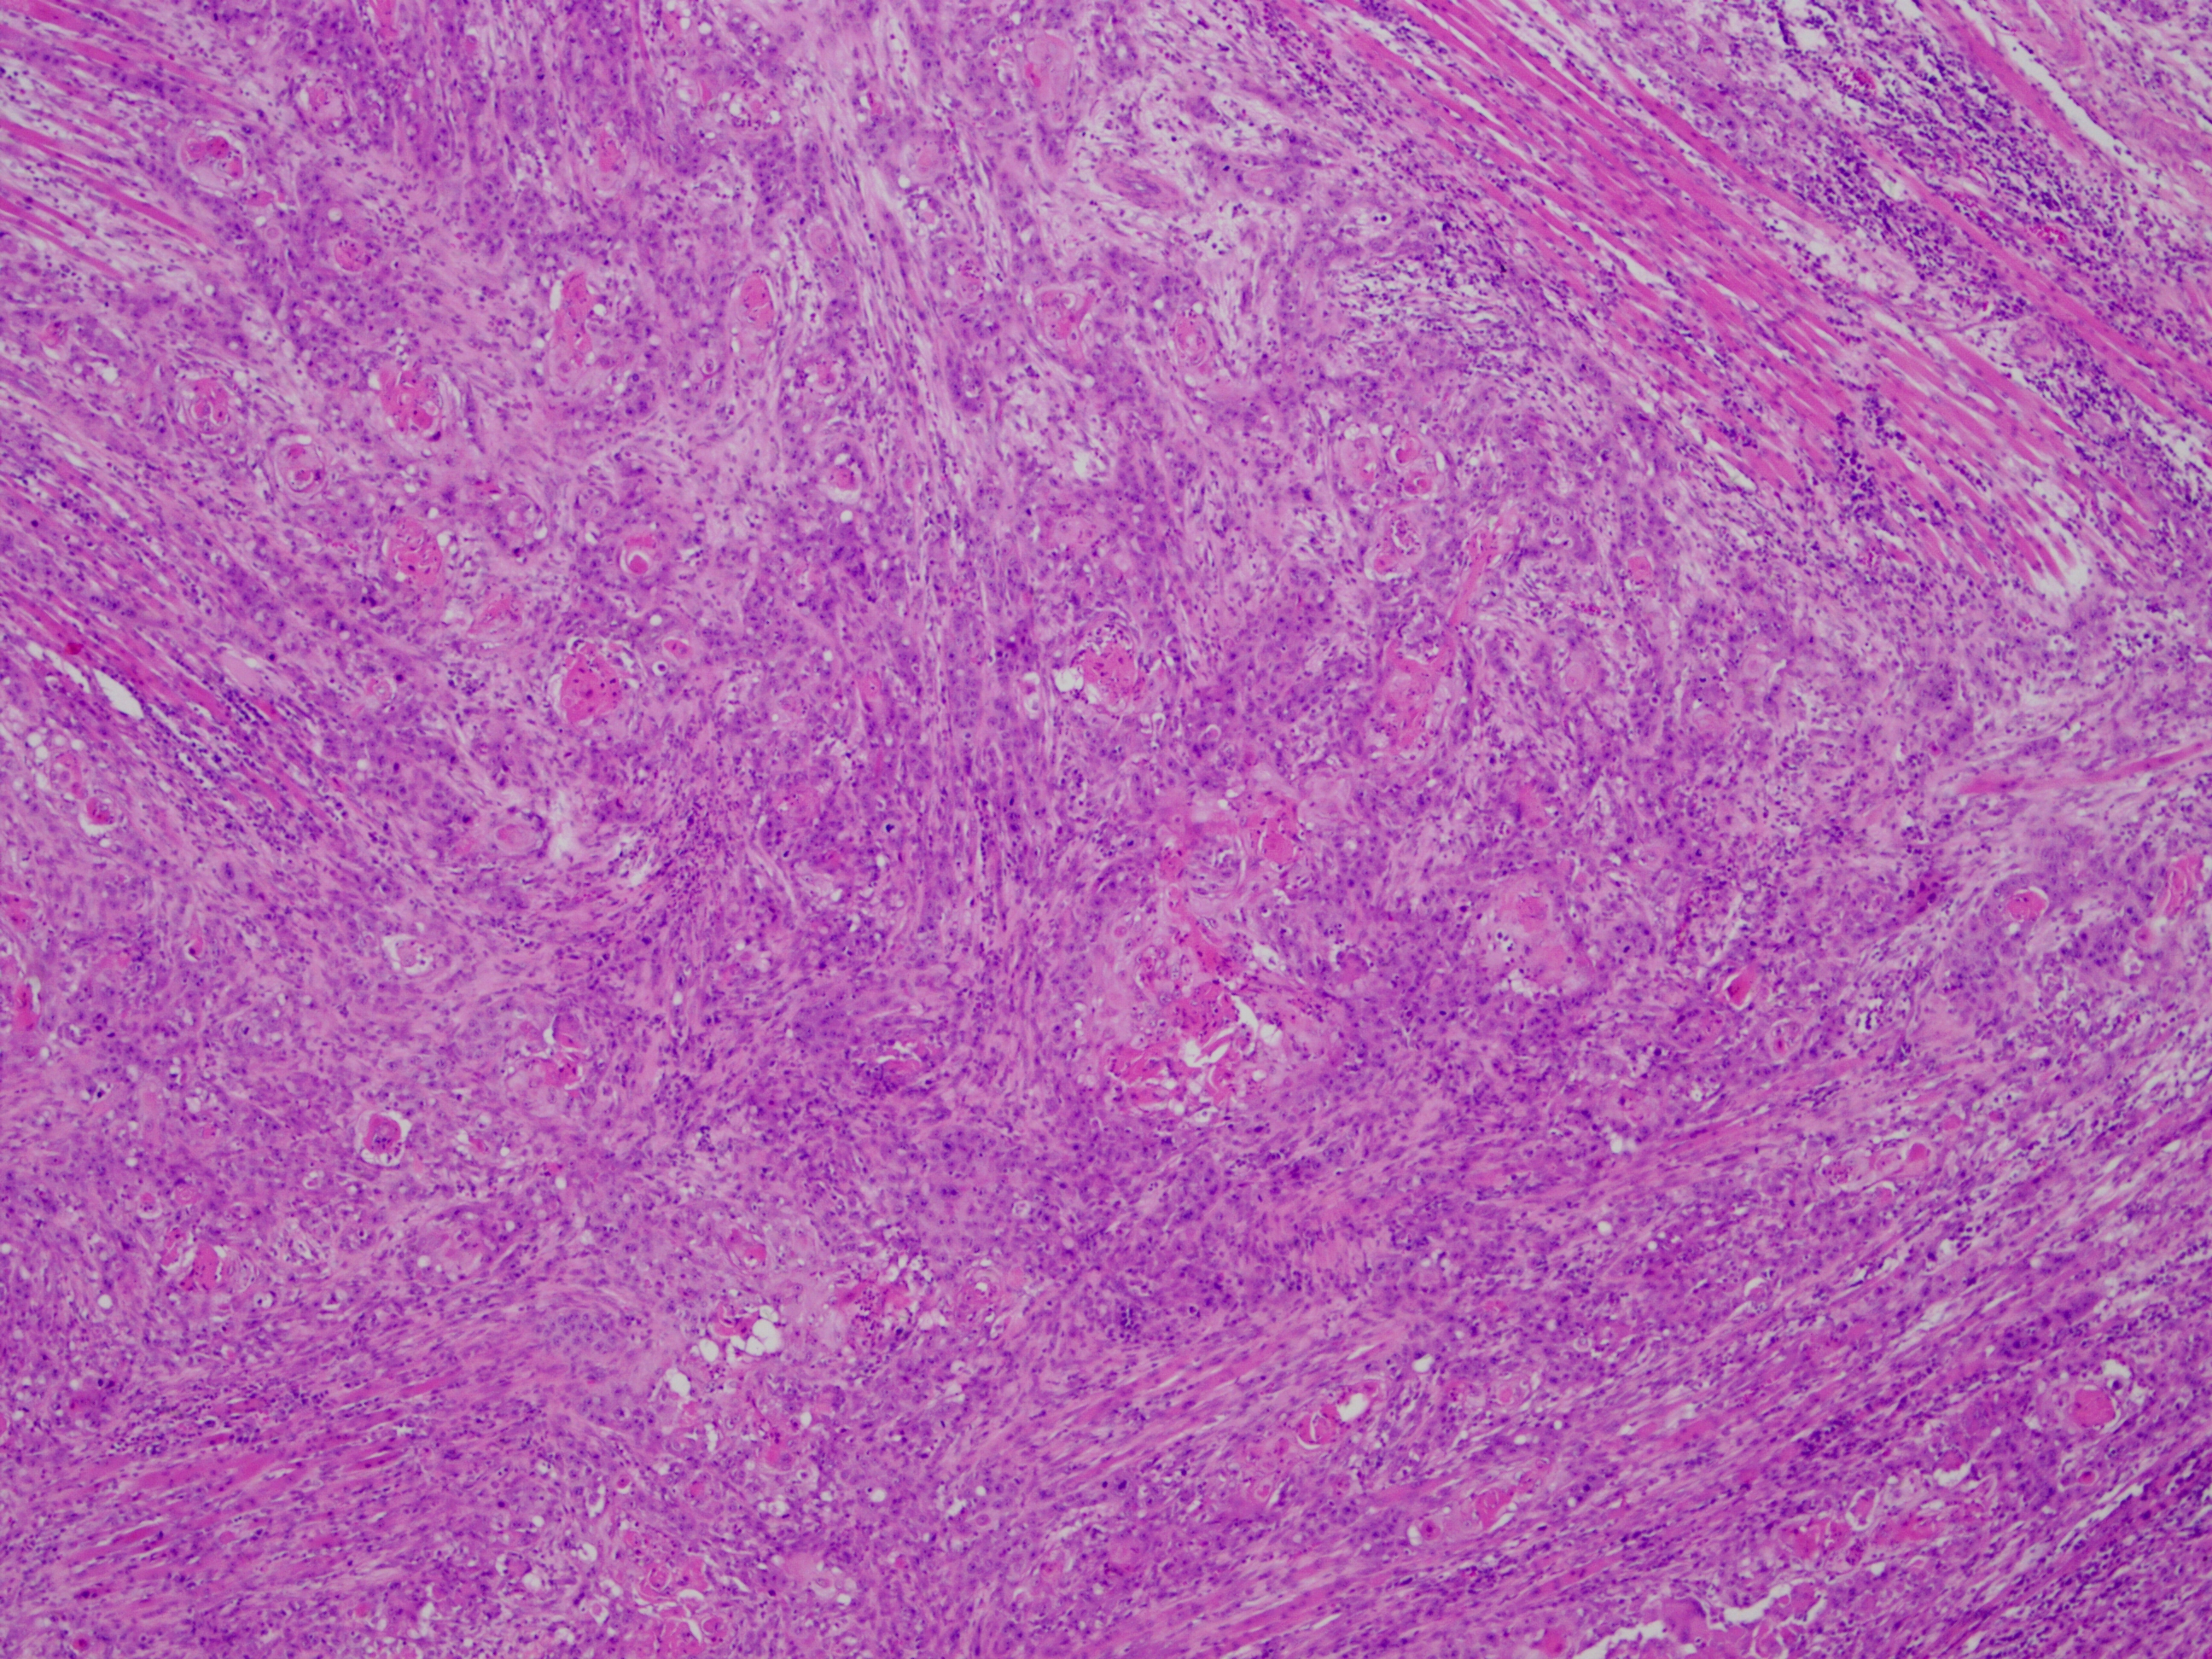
View 1: original magnification x40.
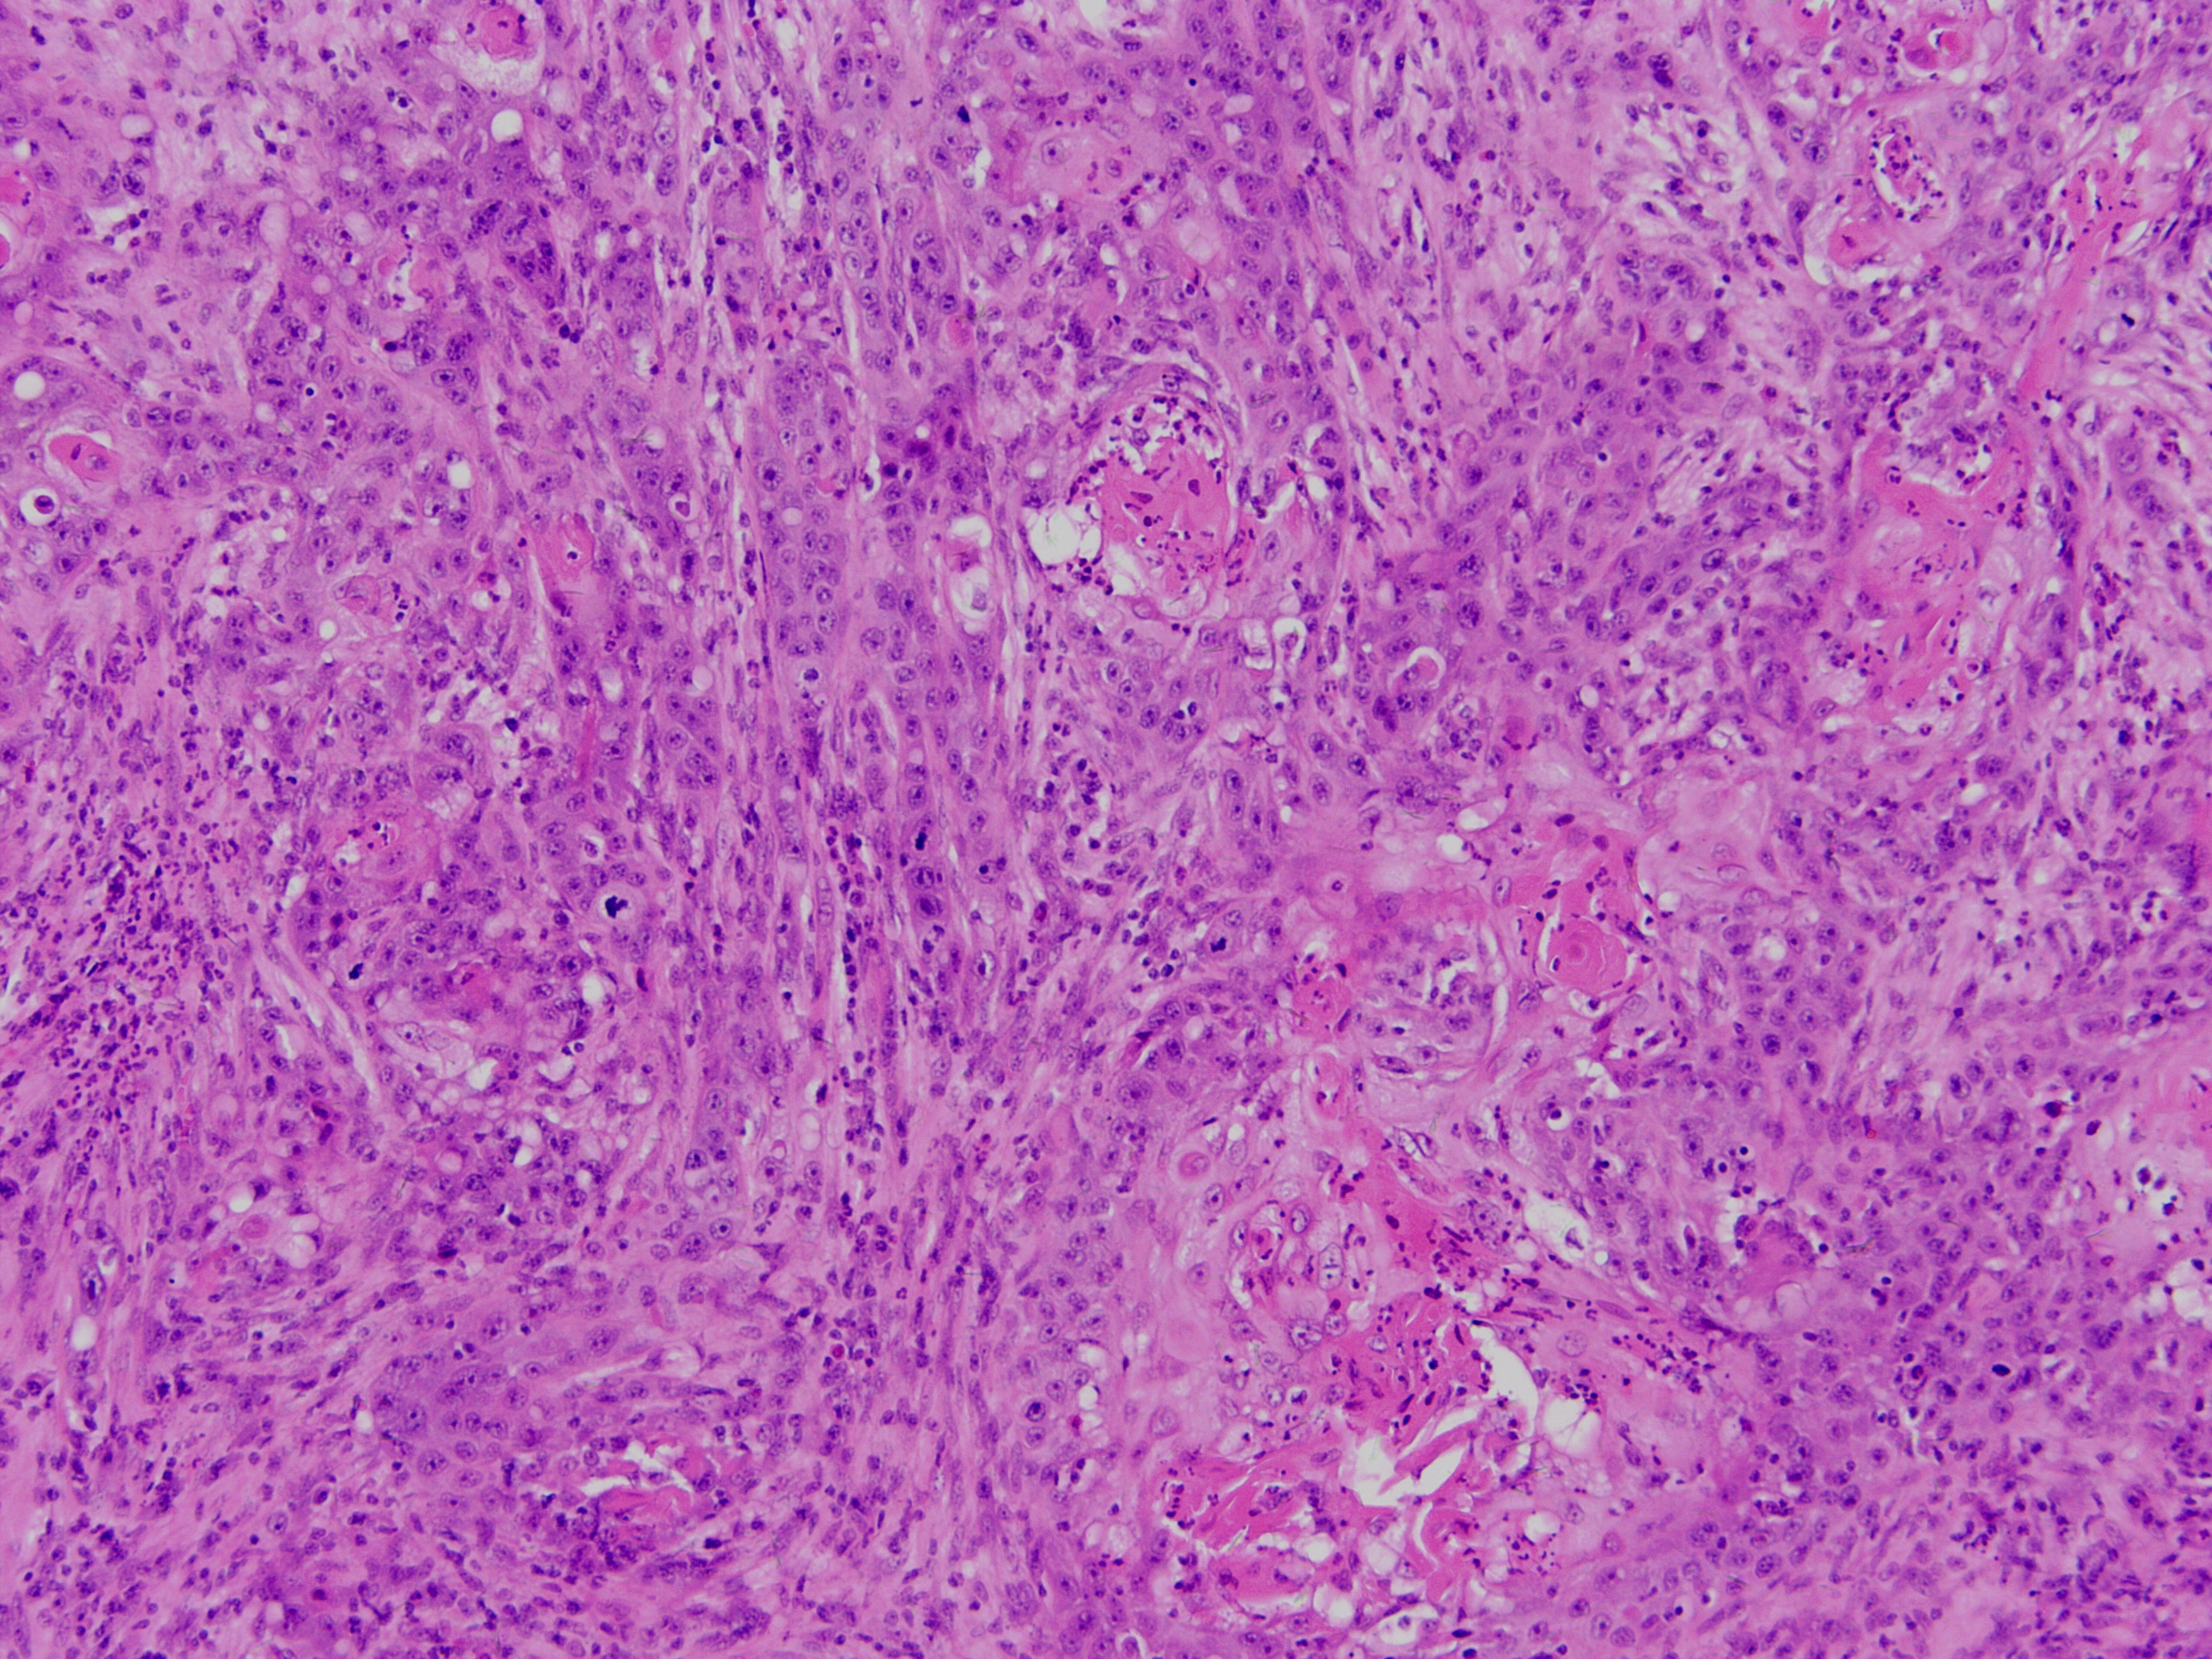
View 2: original magnification x100.
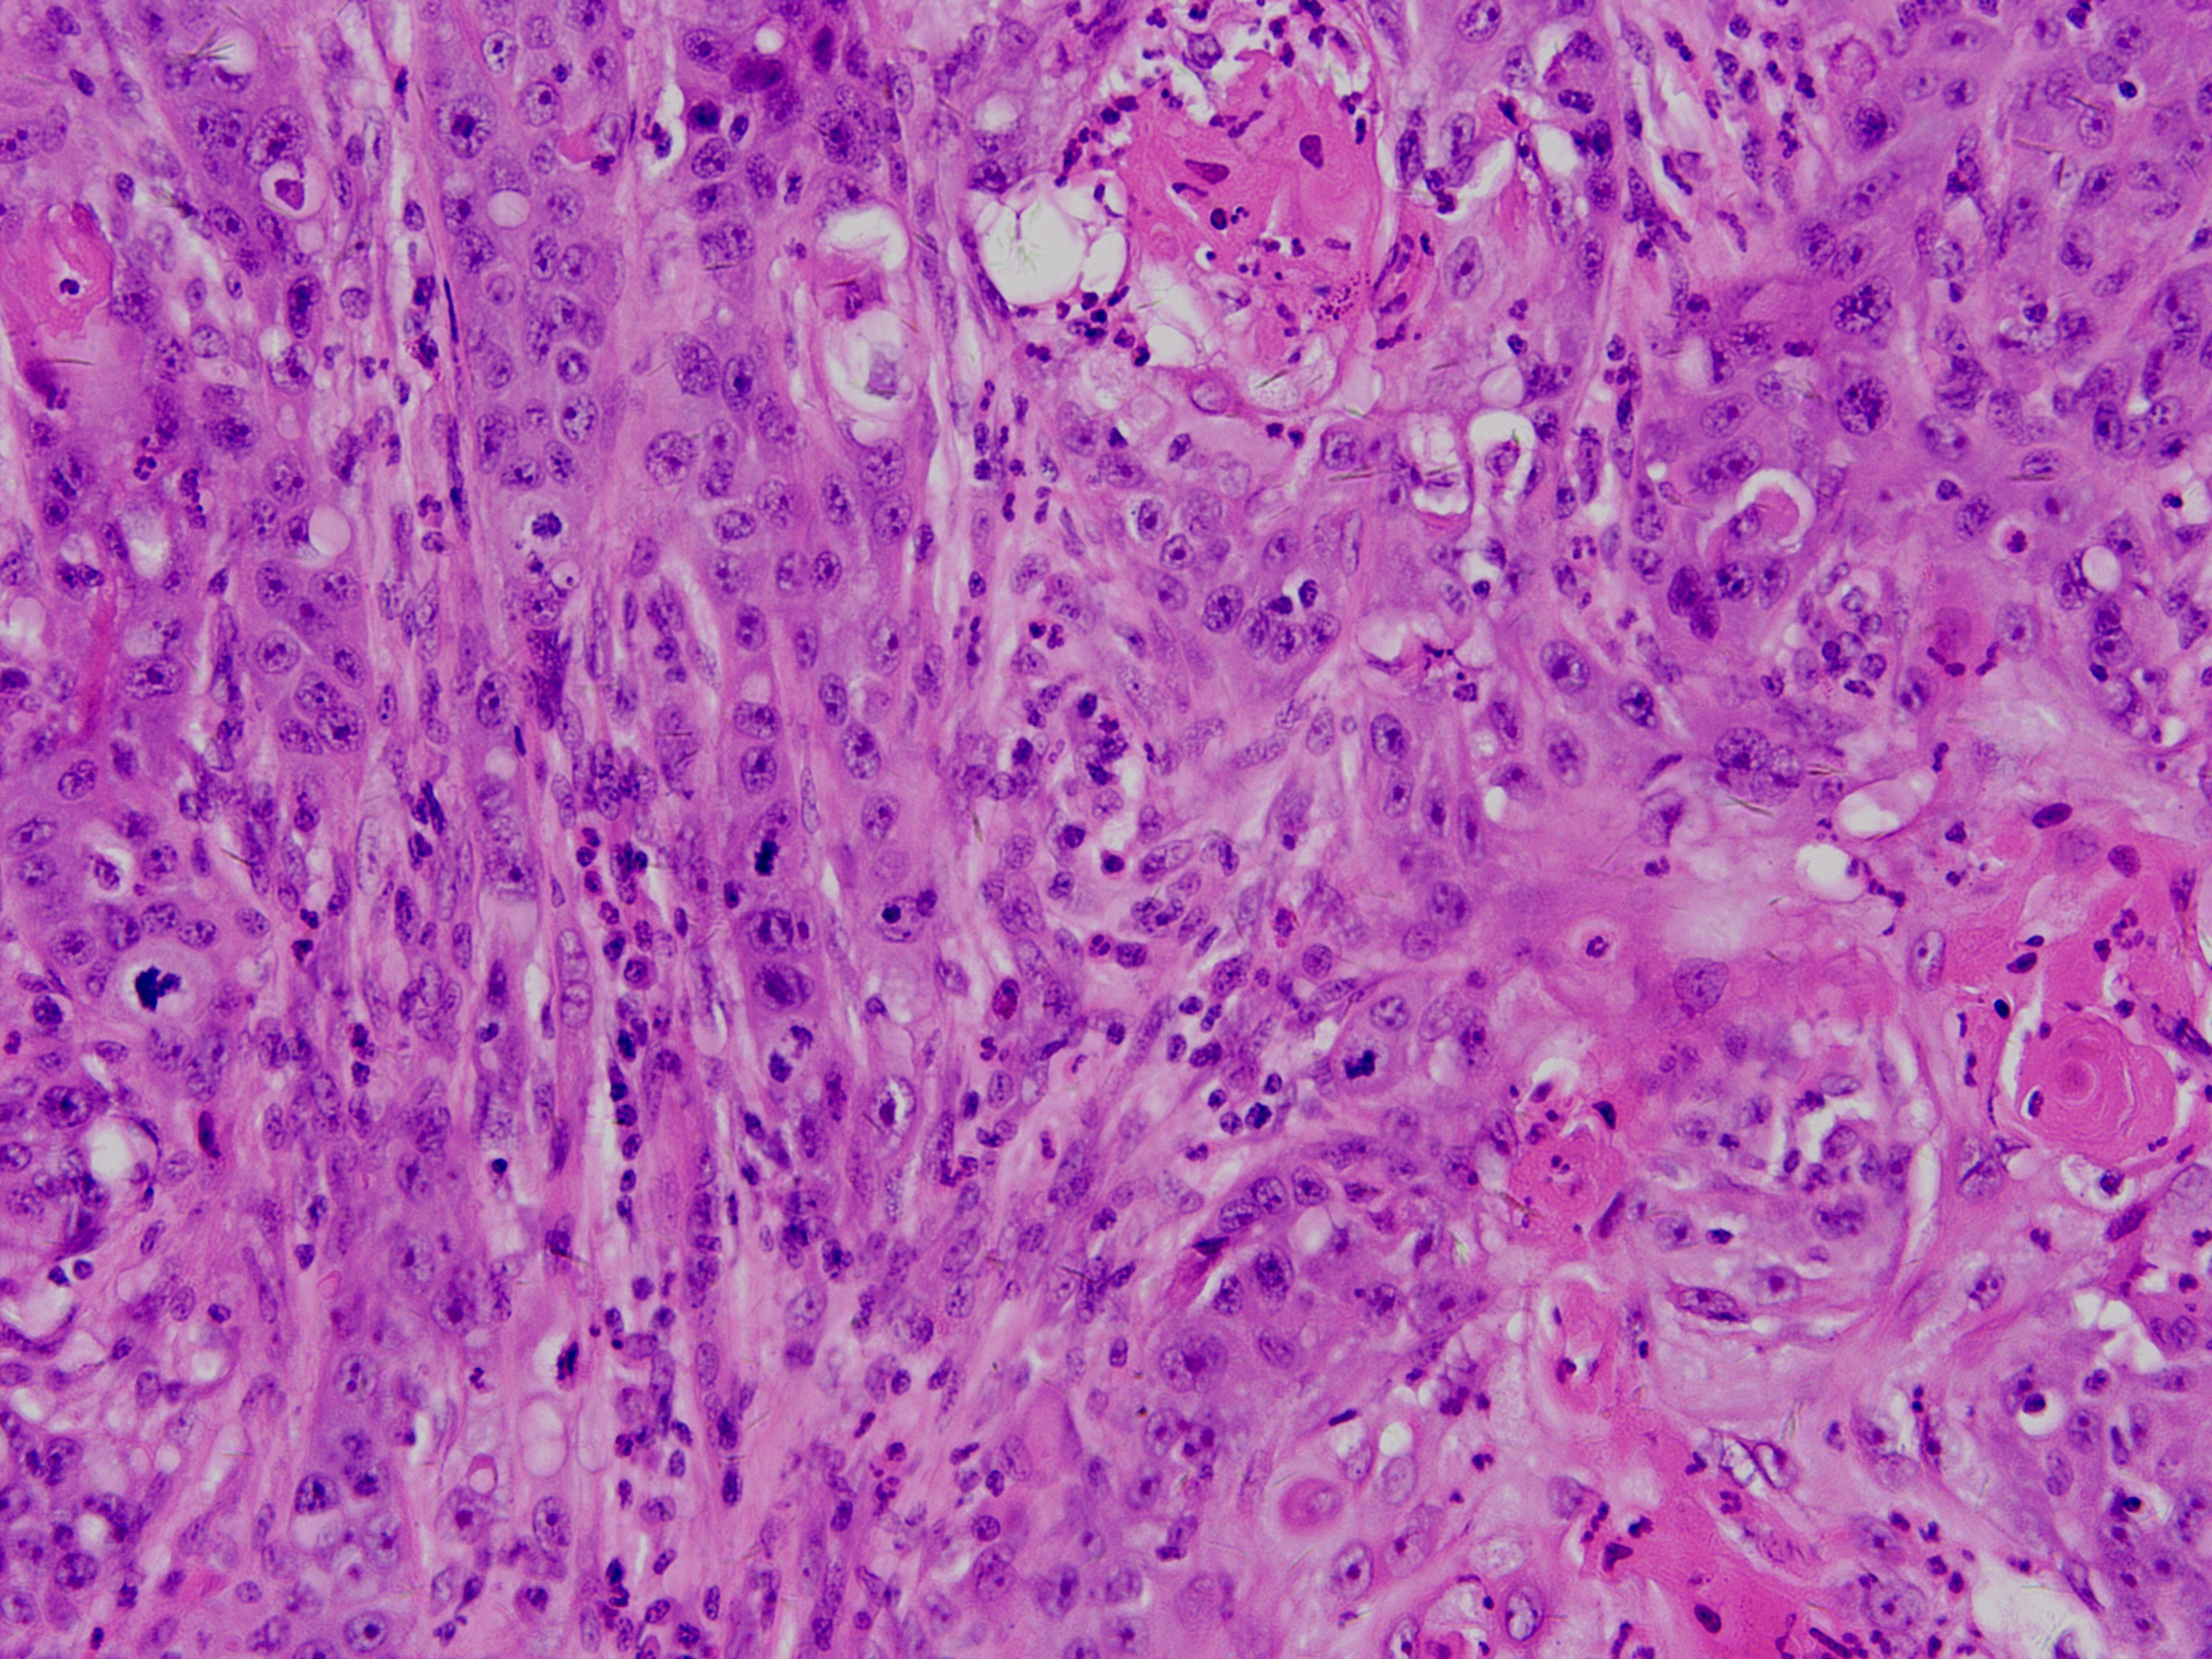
View 3: original magnification x200.
Paraffin section from the tongue, H&E: three views of one area from the core of the tumor.
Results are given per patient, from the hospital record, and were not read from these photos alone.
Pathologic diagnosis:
Moderately differentiated oral squamous cell carcinoma.
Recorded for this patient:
The record also documents vascular invasion. The record shows no perineural invasion (PNI) or lymph node metastasis. The resection margin was clear of tumor.